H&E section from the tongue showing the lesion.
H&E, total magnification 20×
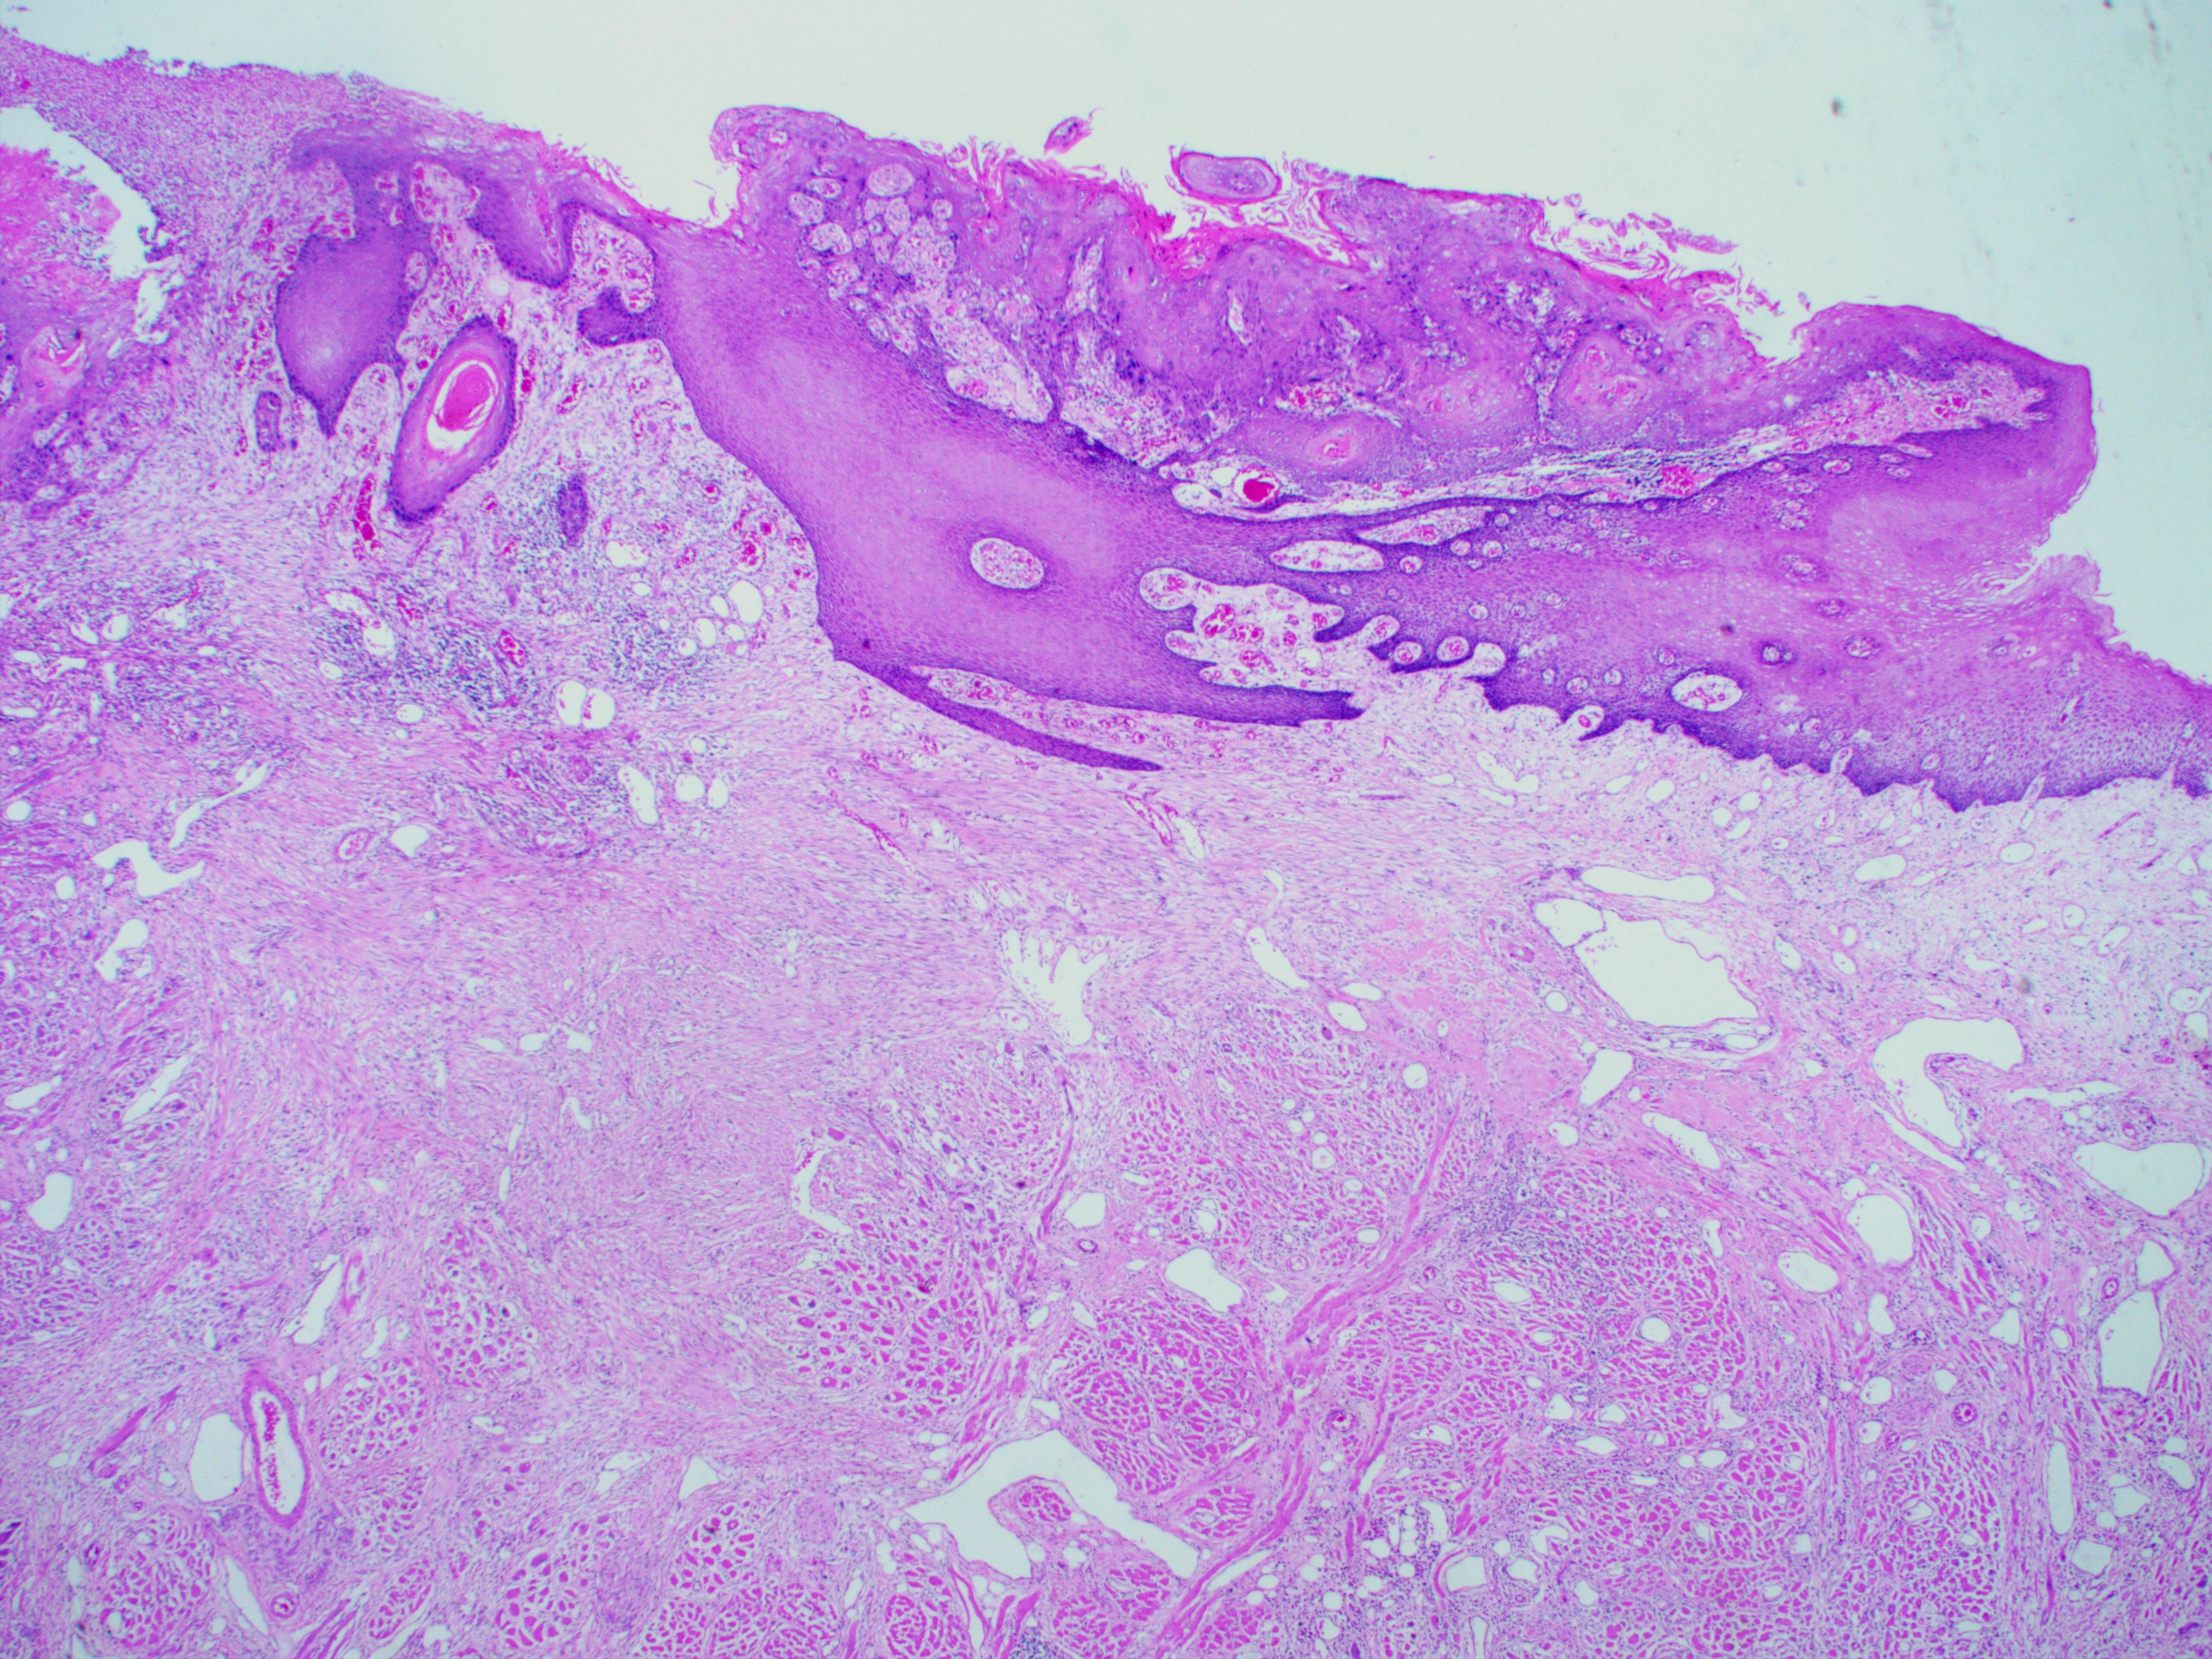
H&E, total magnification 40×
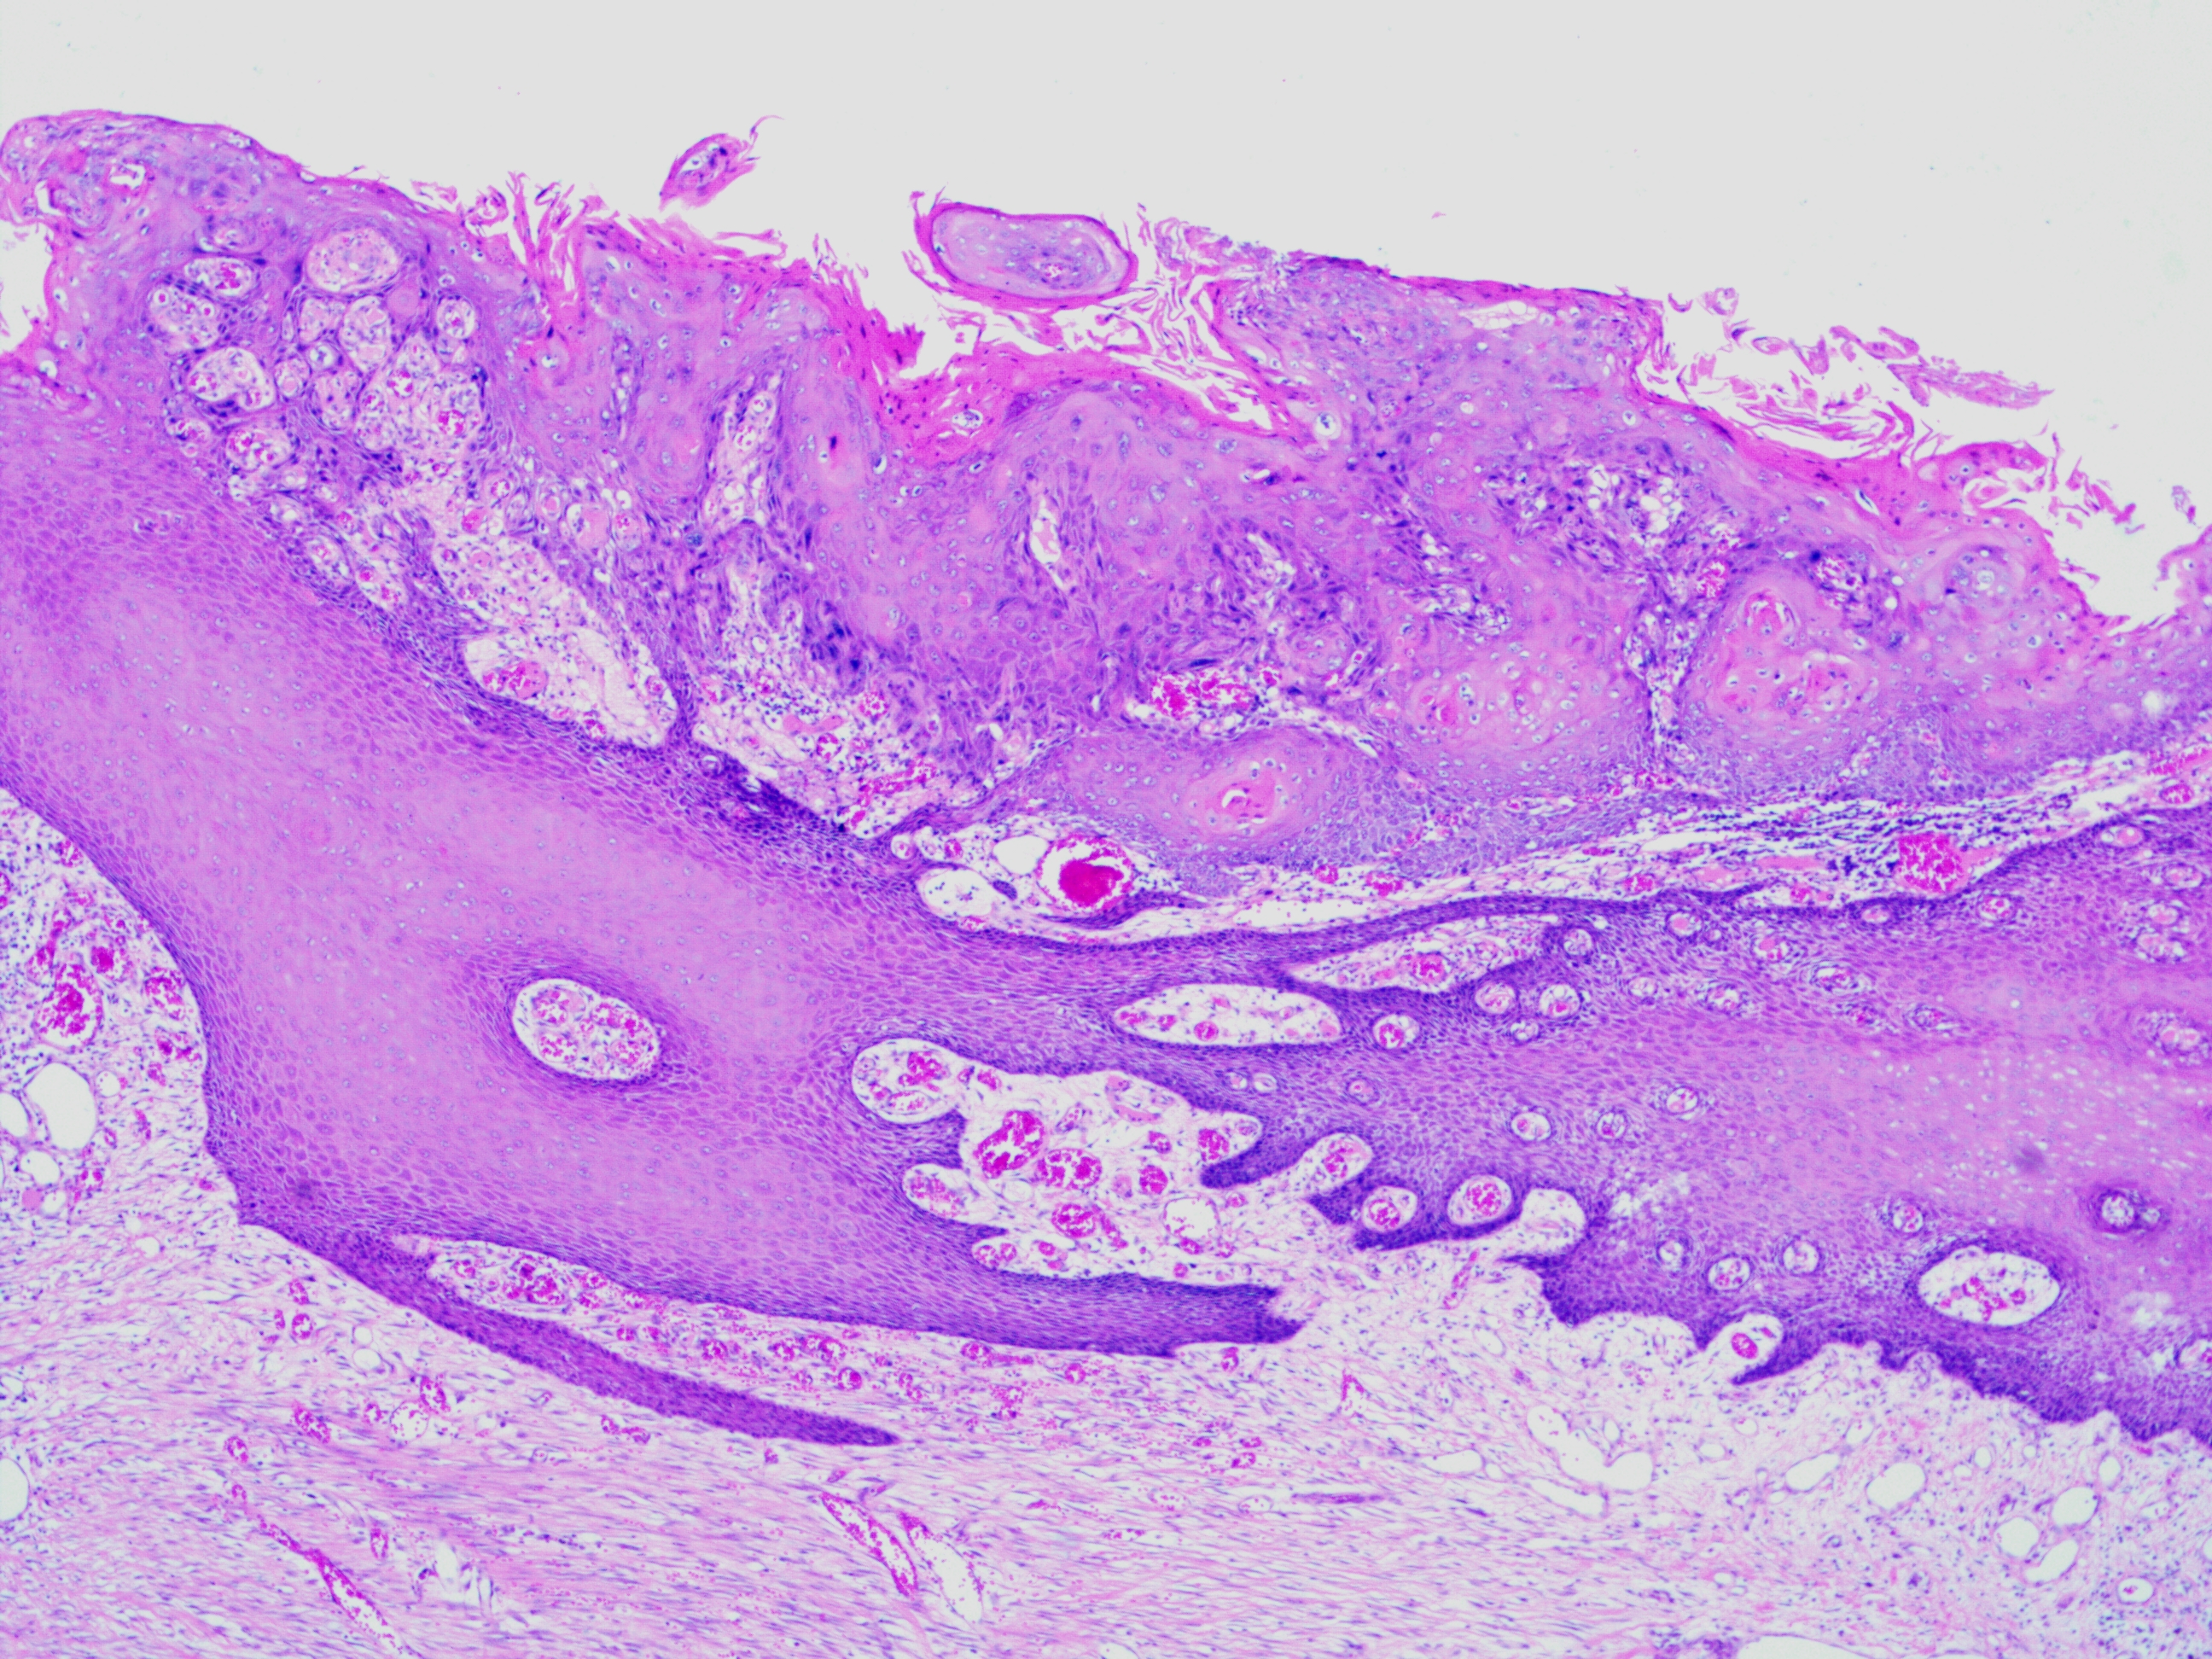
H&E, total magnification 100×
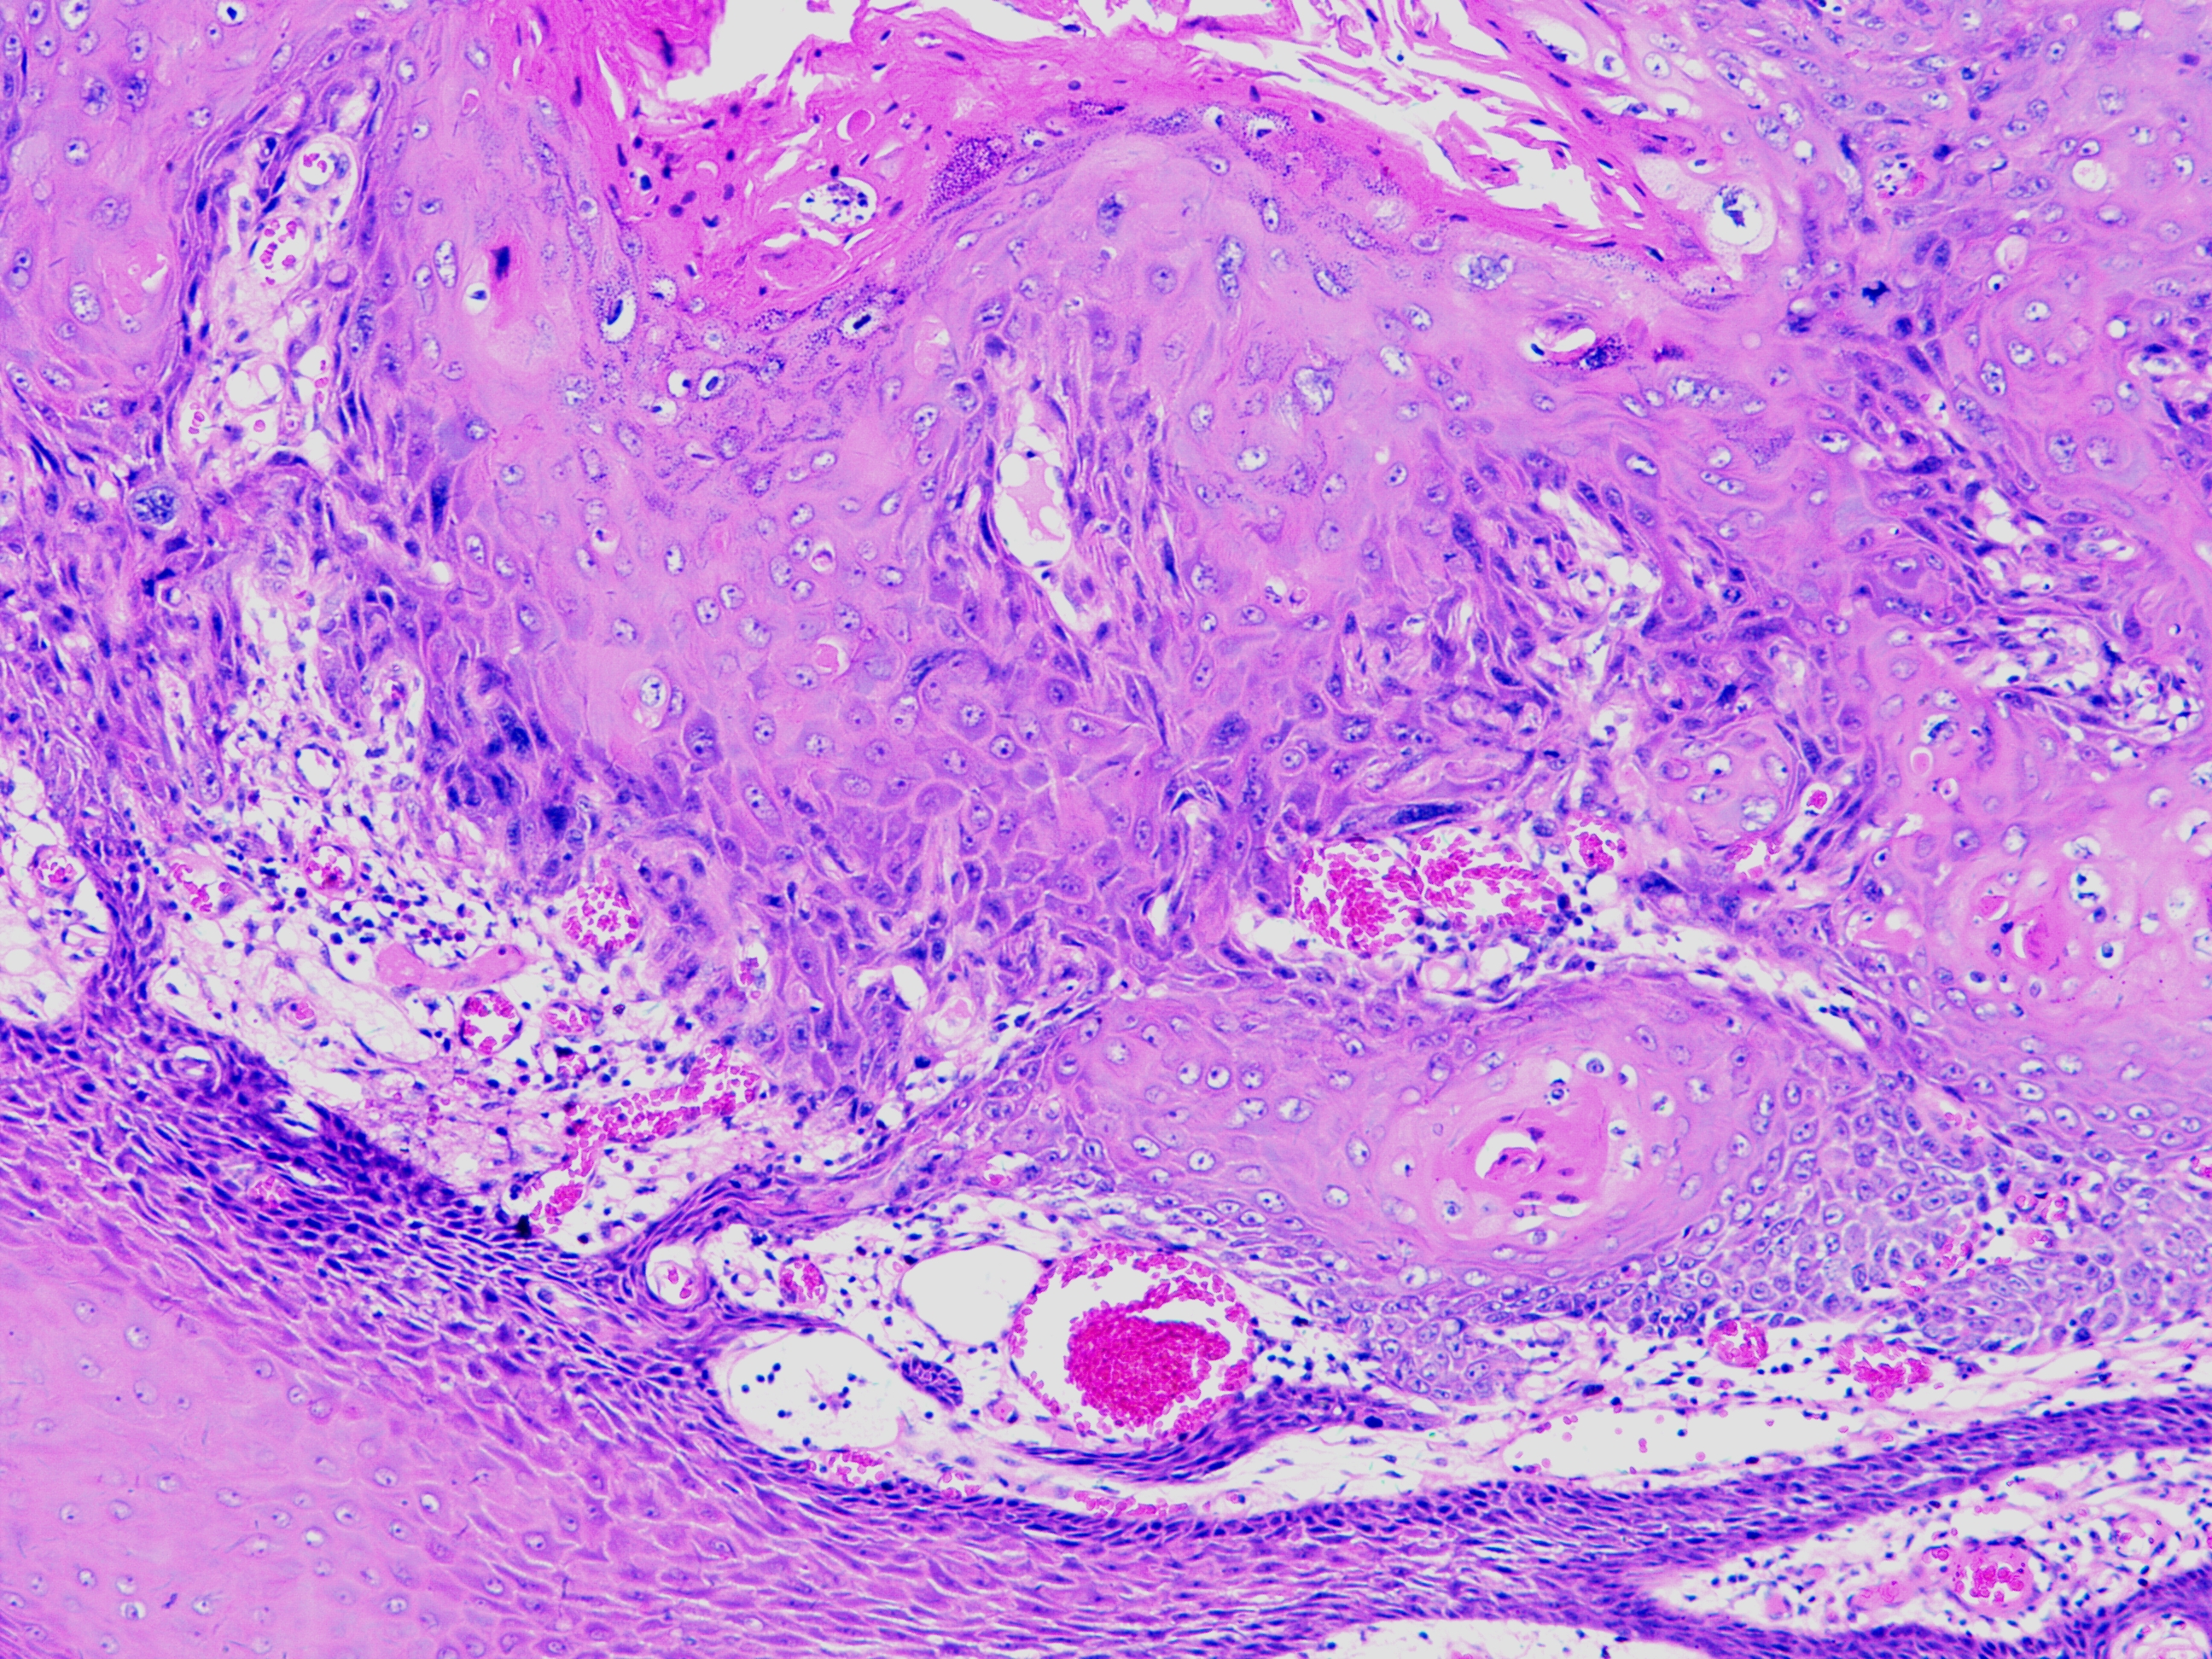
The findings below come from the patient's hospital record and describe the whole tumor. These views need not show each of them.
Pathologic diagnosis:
Well differentiated squamous cell carcinoma (G1).
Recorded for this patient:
There is no record of vascular invasion, perineural invasion (PNI) or metastasis to head and neck lymph nodes. The record gives the surgical margin as negative.